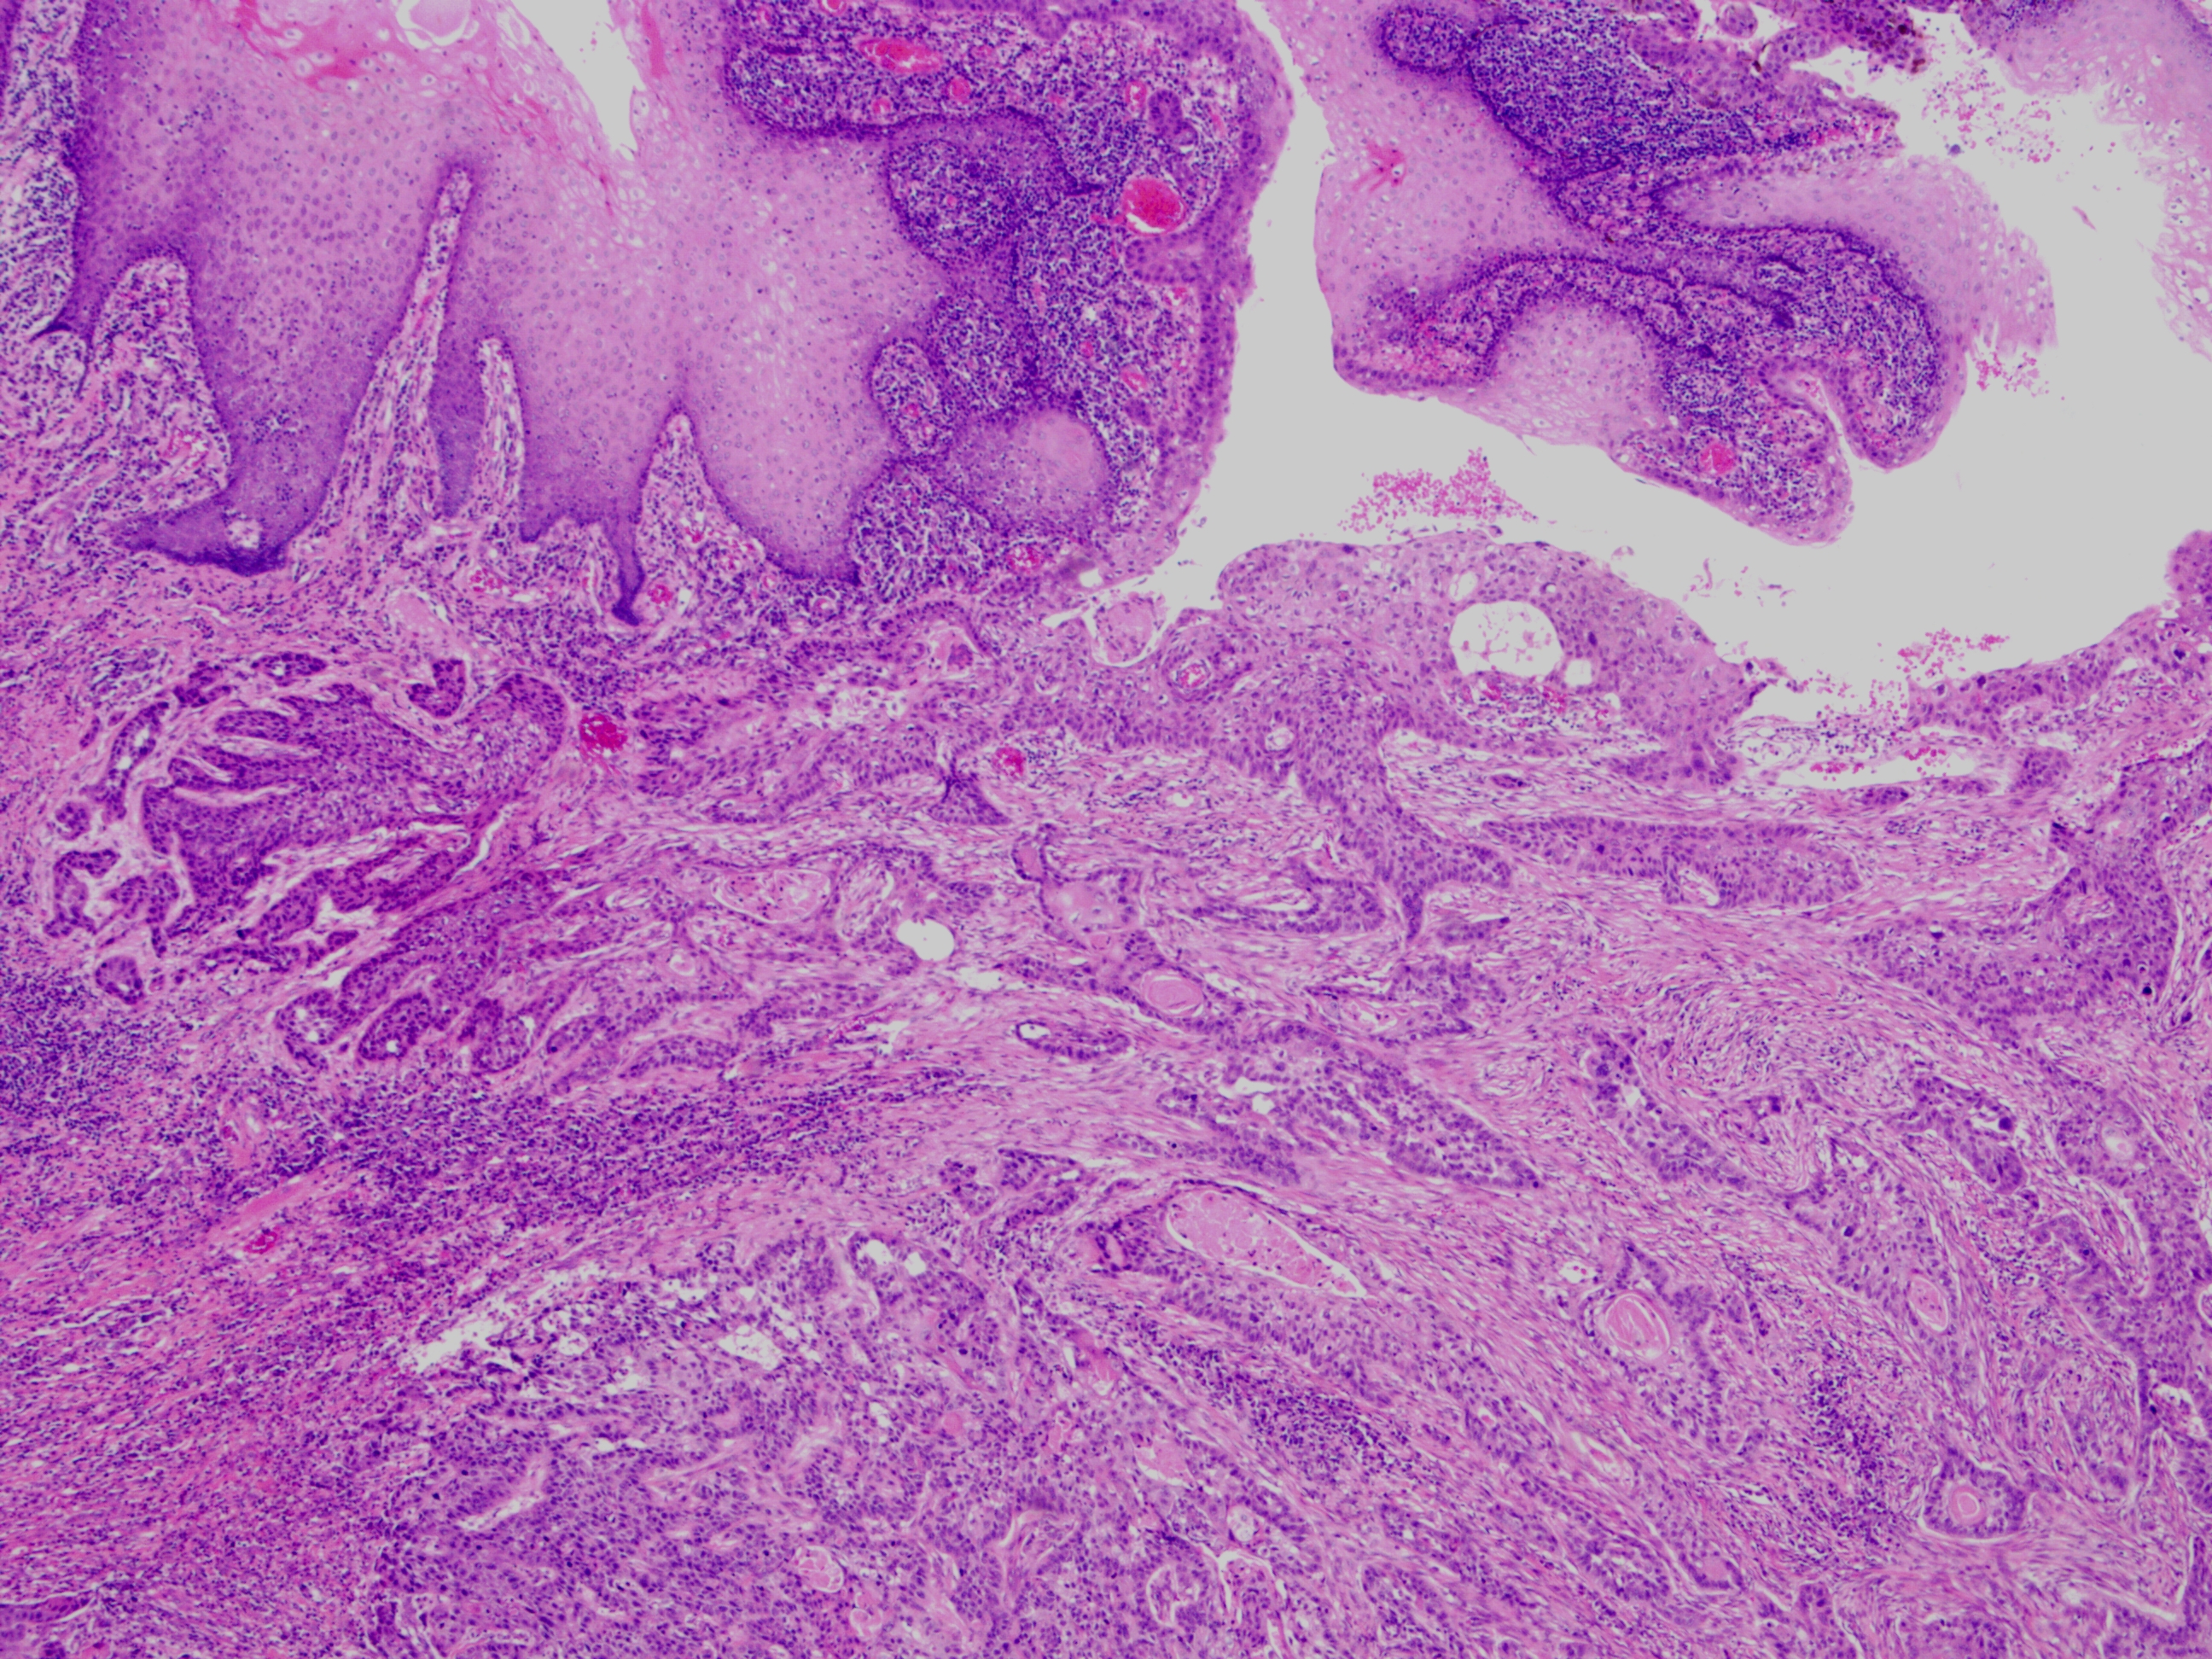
Above: total magnification 40×.
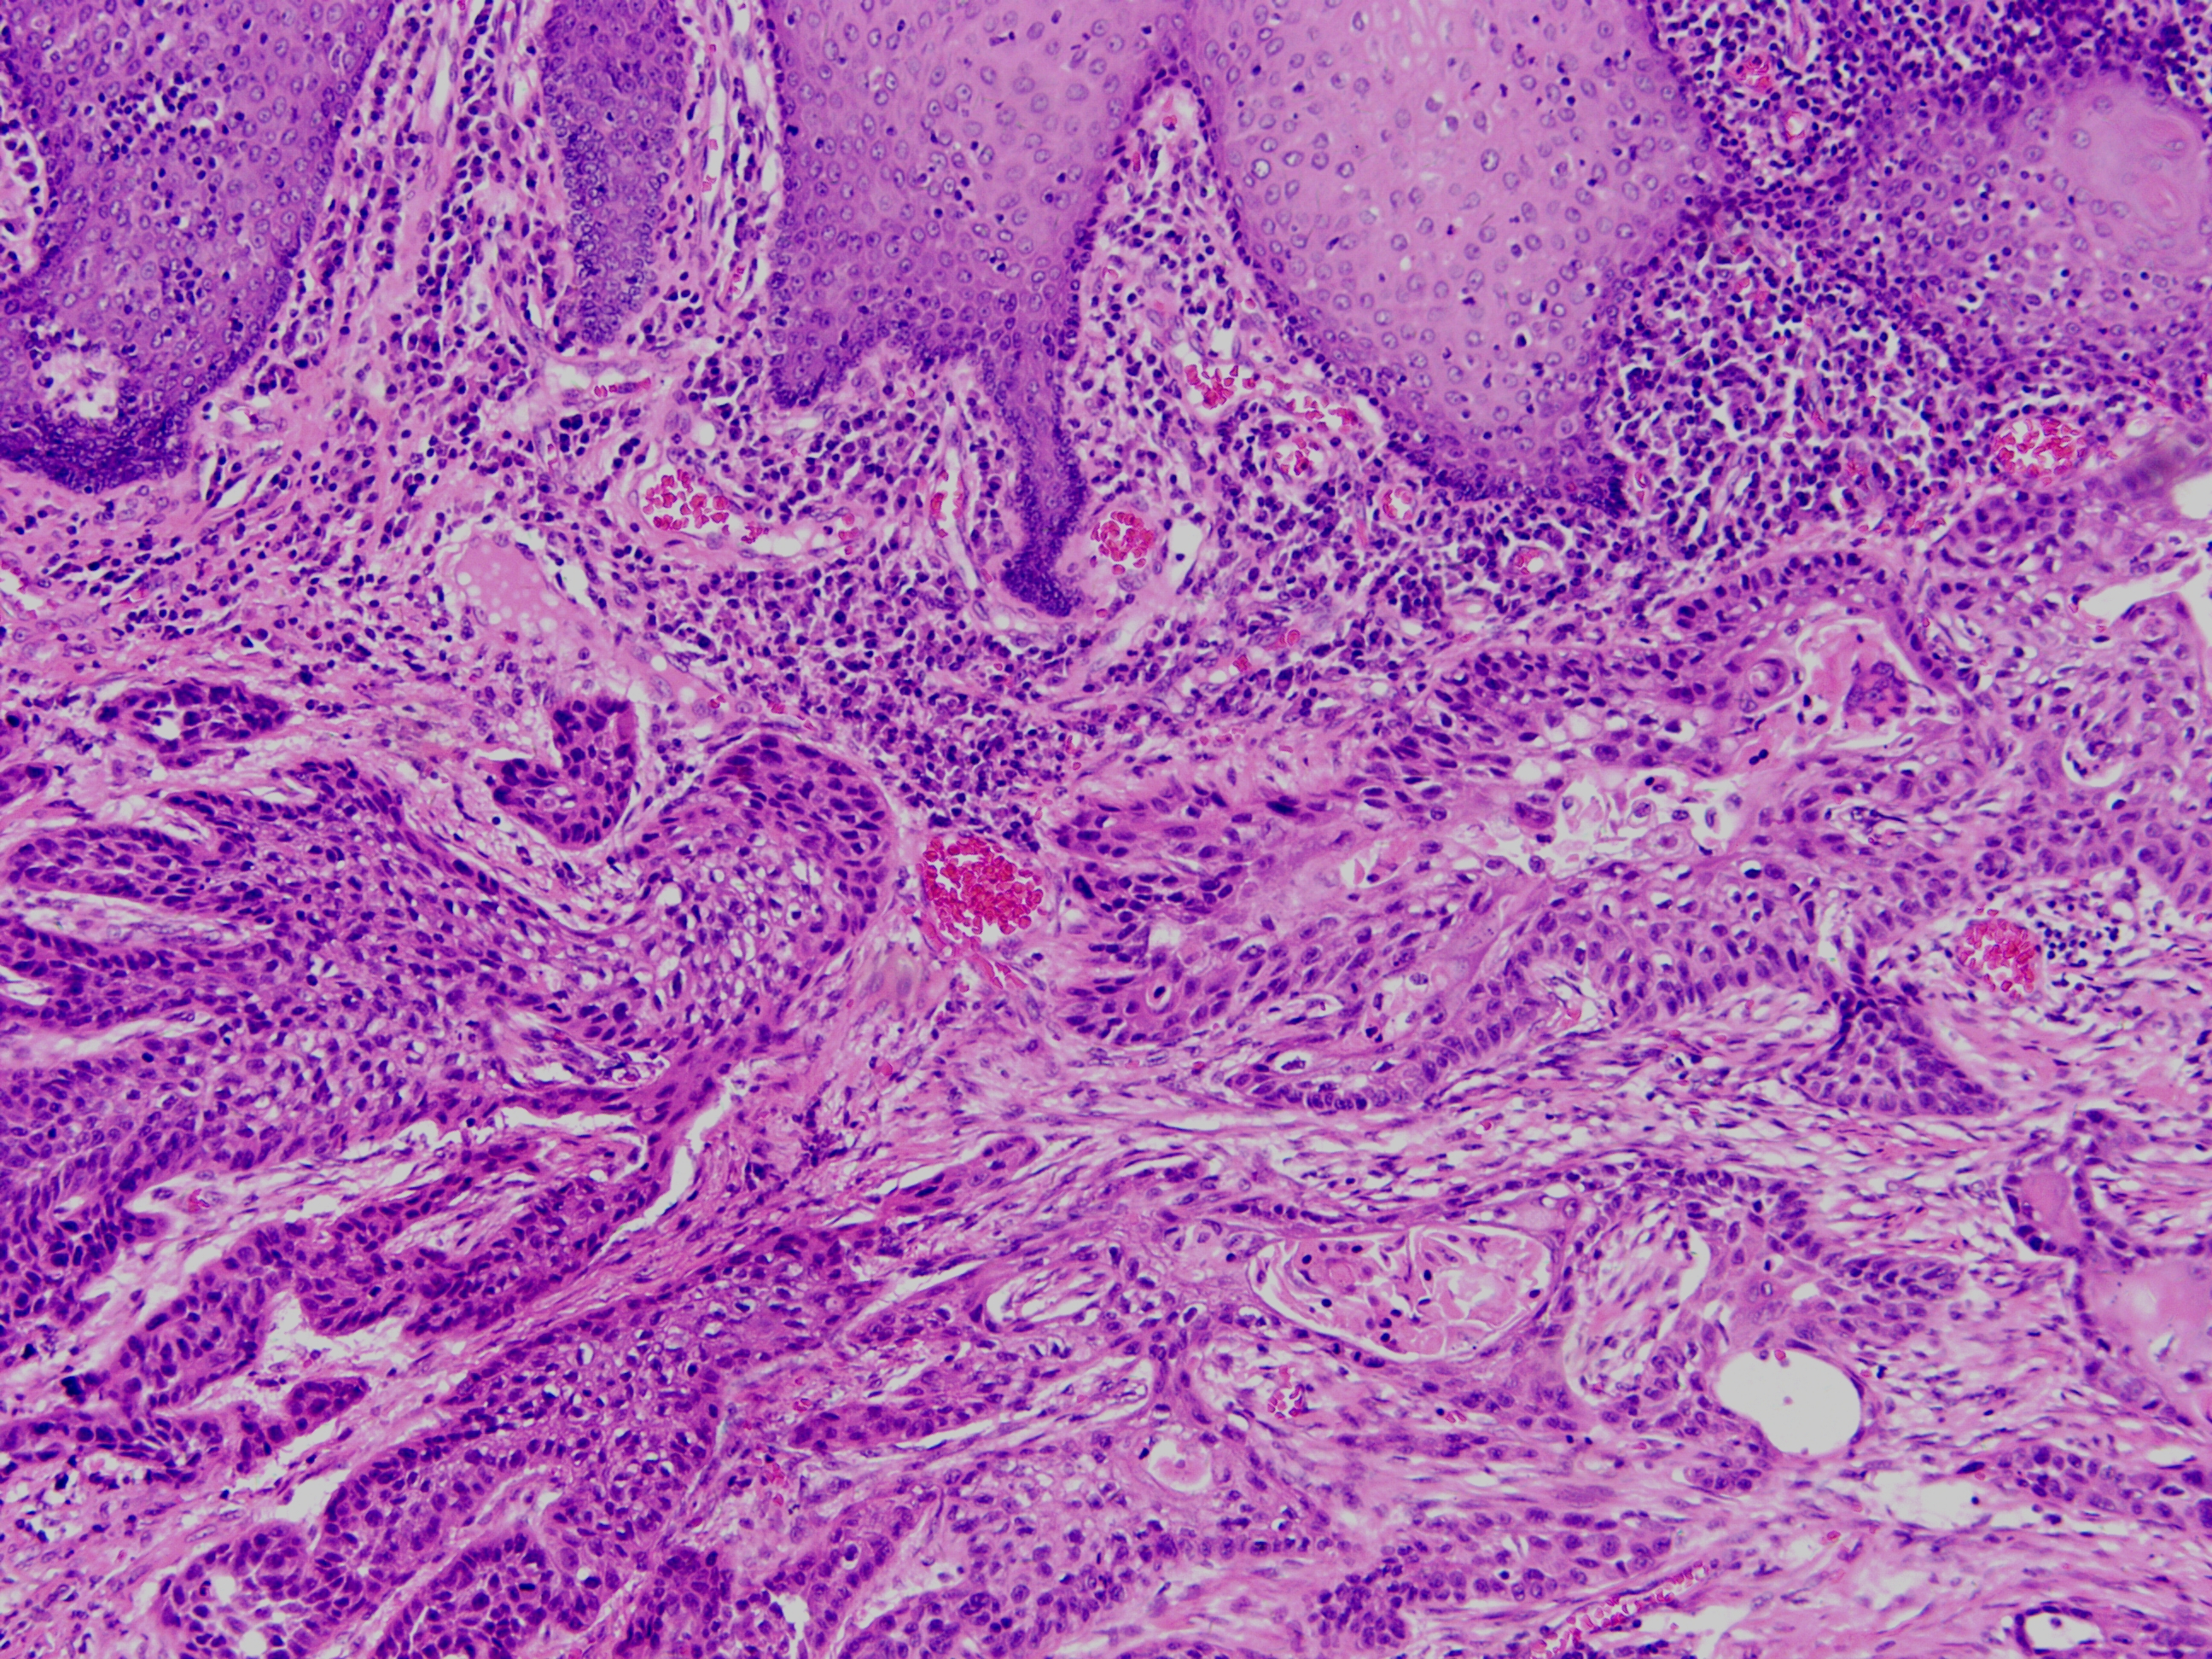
Above: total magnification 100×.
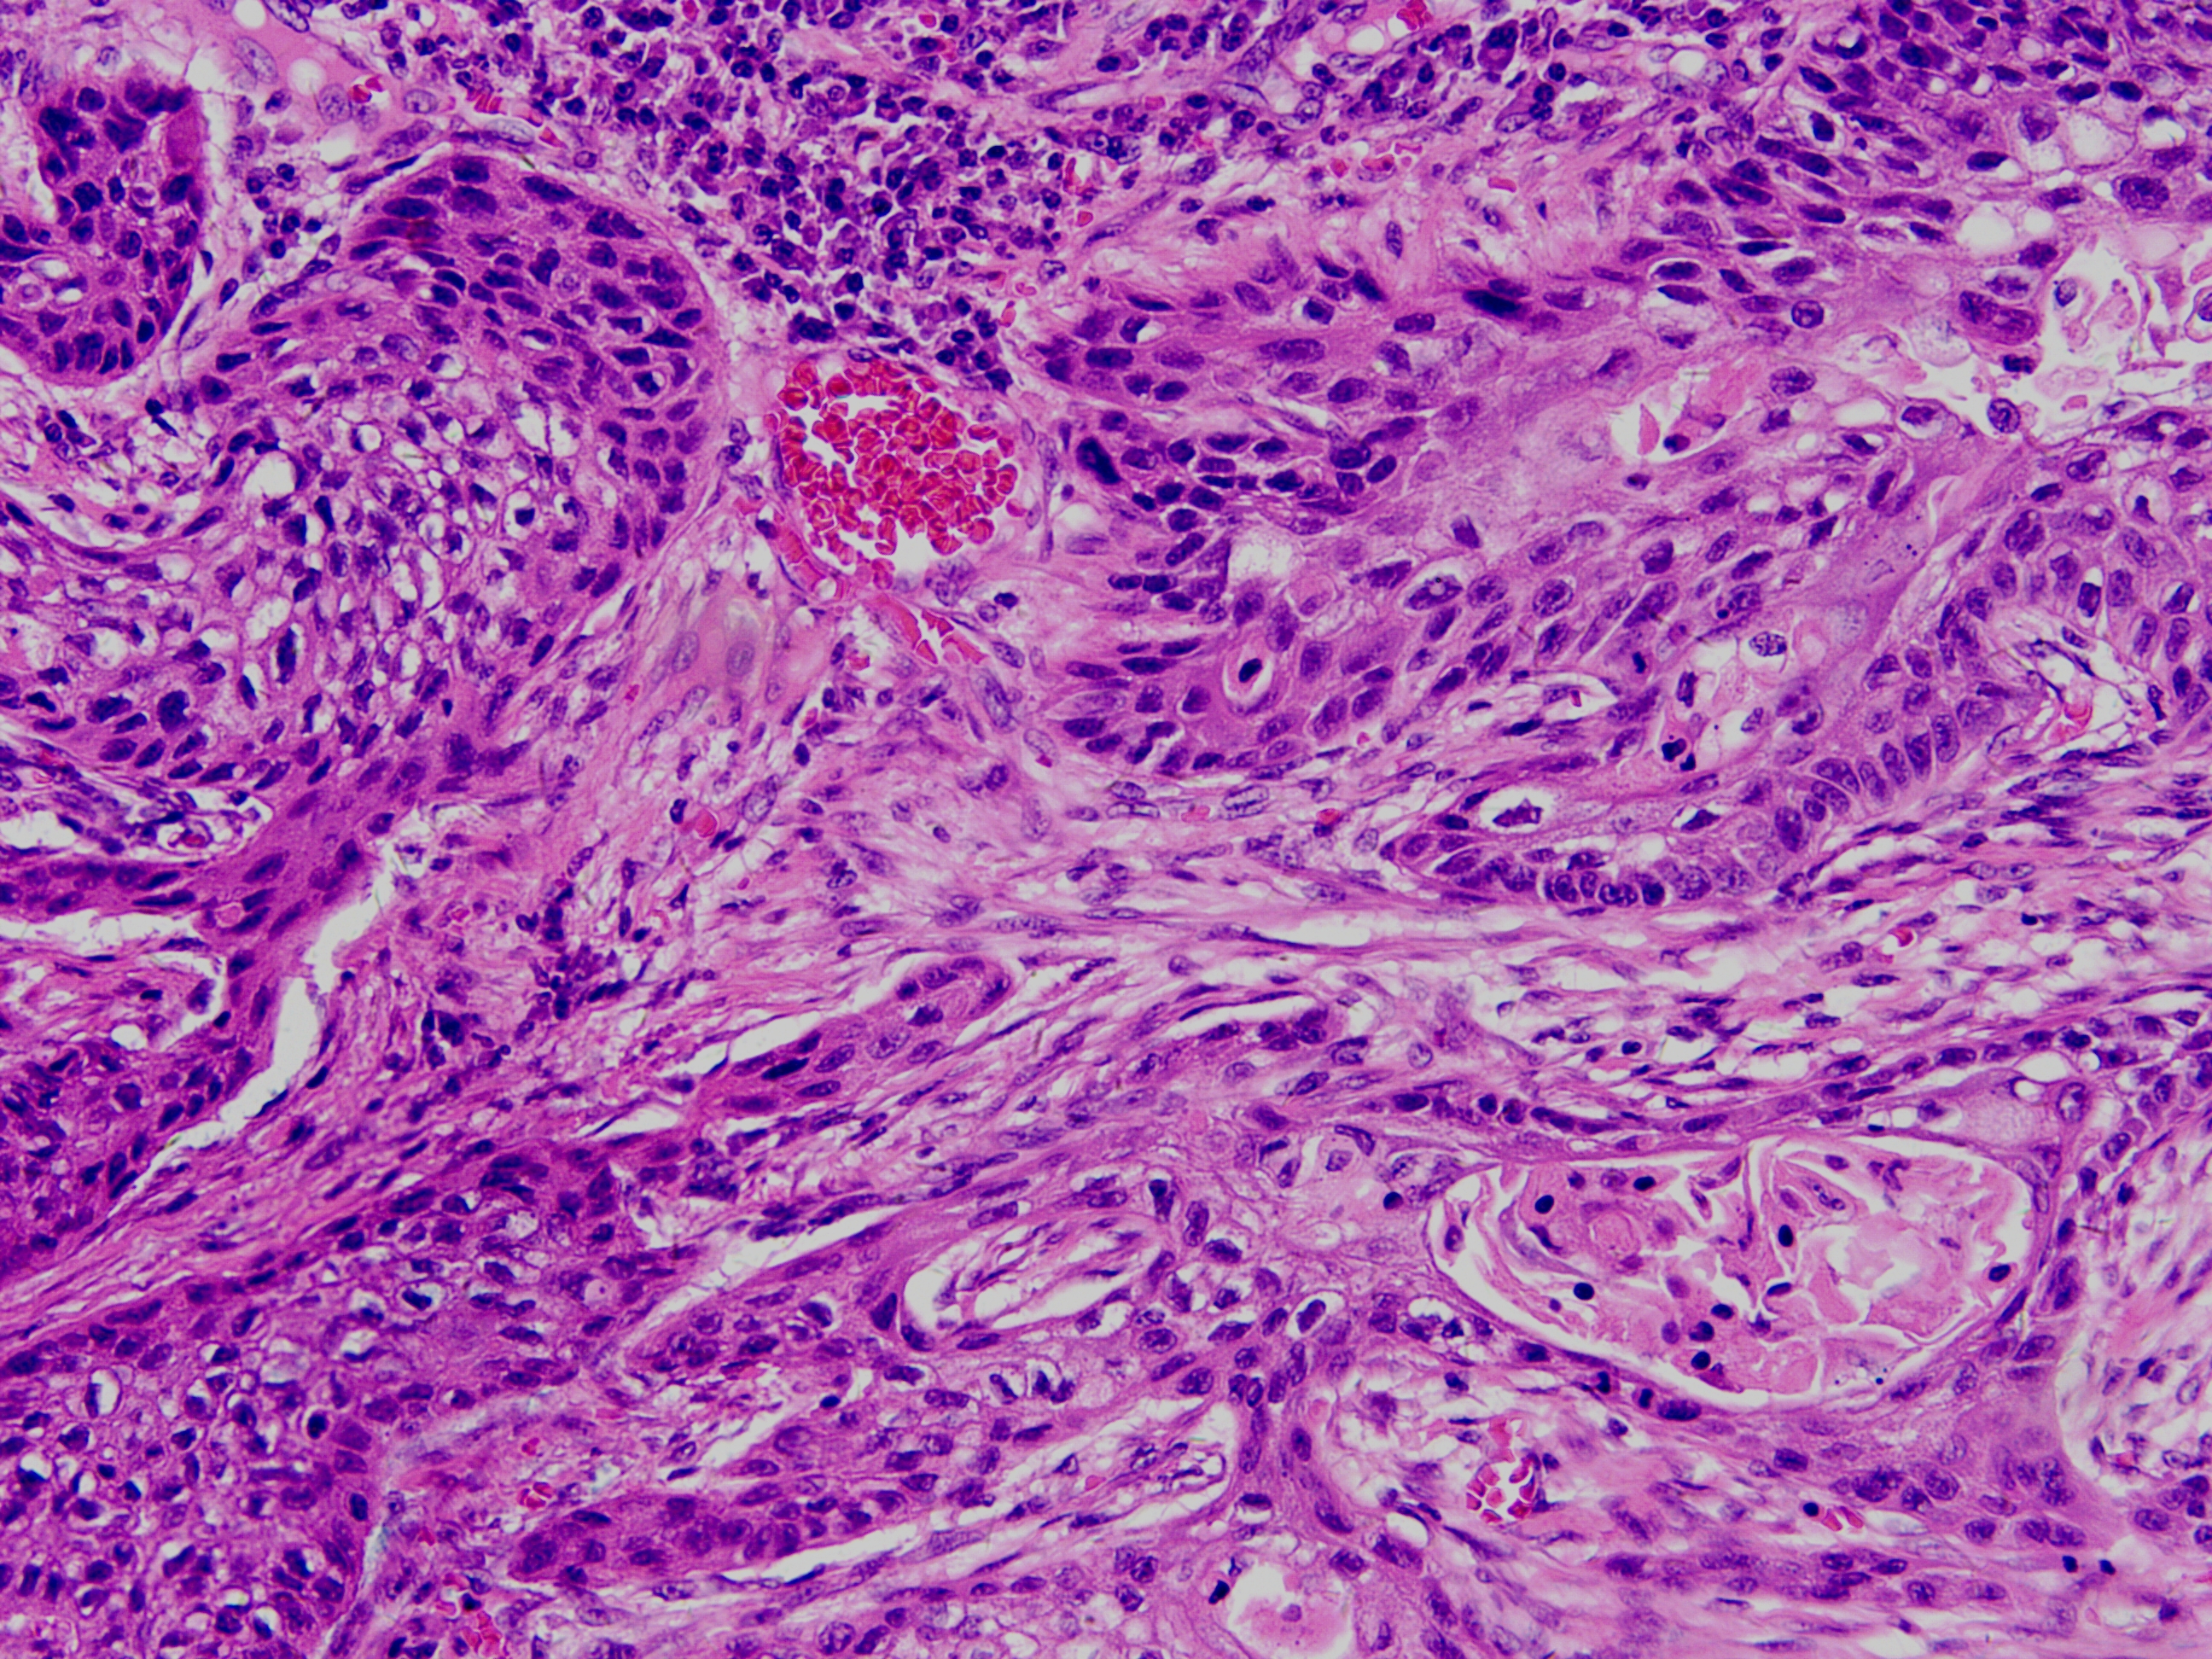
Above: total magnification 200×.
Three microscope photos: a lesion removed from the tongue, stained with H&E, showing the lesion.
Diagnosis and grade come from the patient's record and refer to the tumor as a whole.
The tumor was diagnosed as squamous cell carcinoma (SCC), moderately differentiated.